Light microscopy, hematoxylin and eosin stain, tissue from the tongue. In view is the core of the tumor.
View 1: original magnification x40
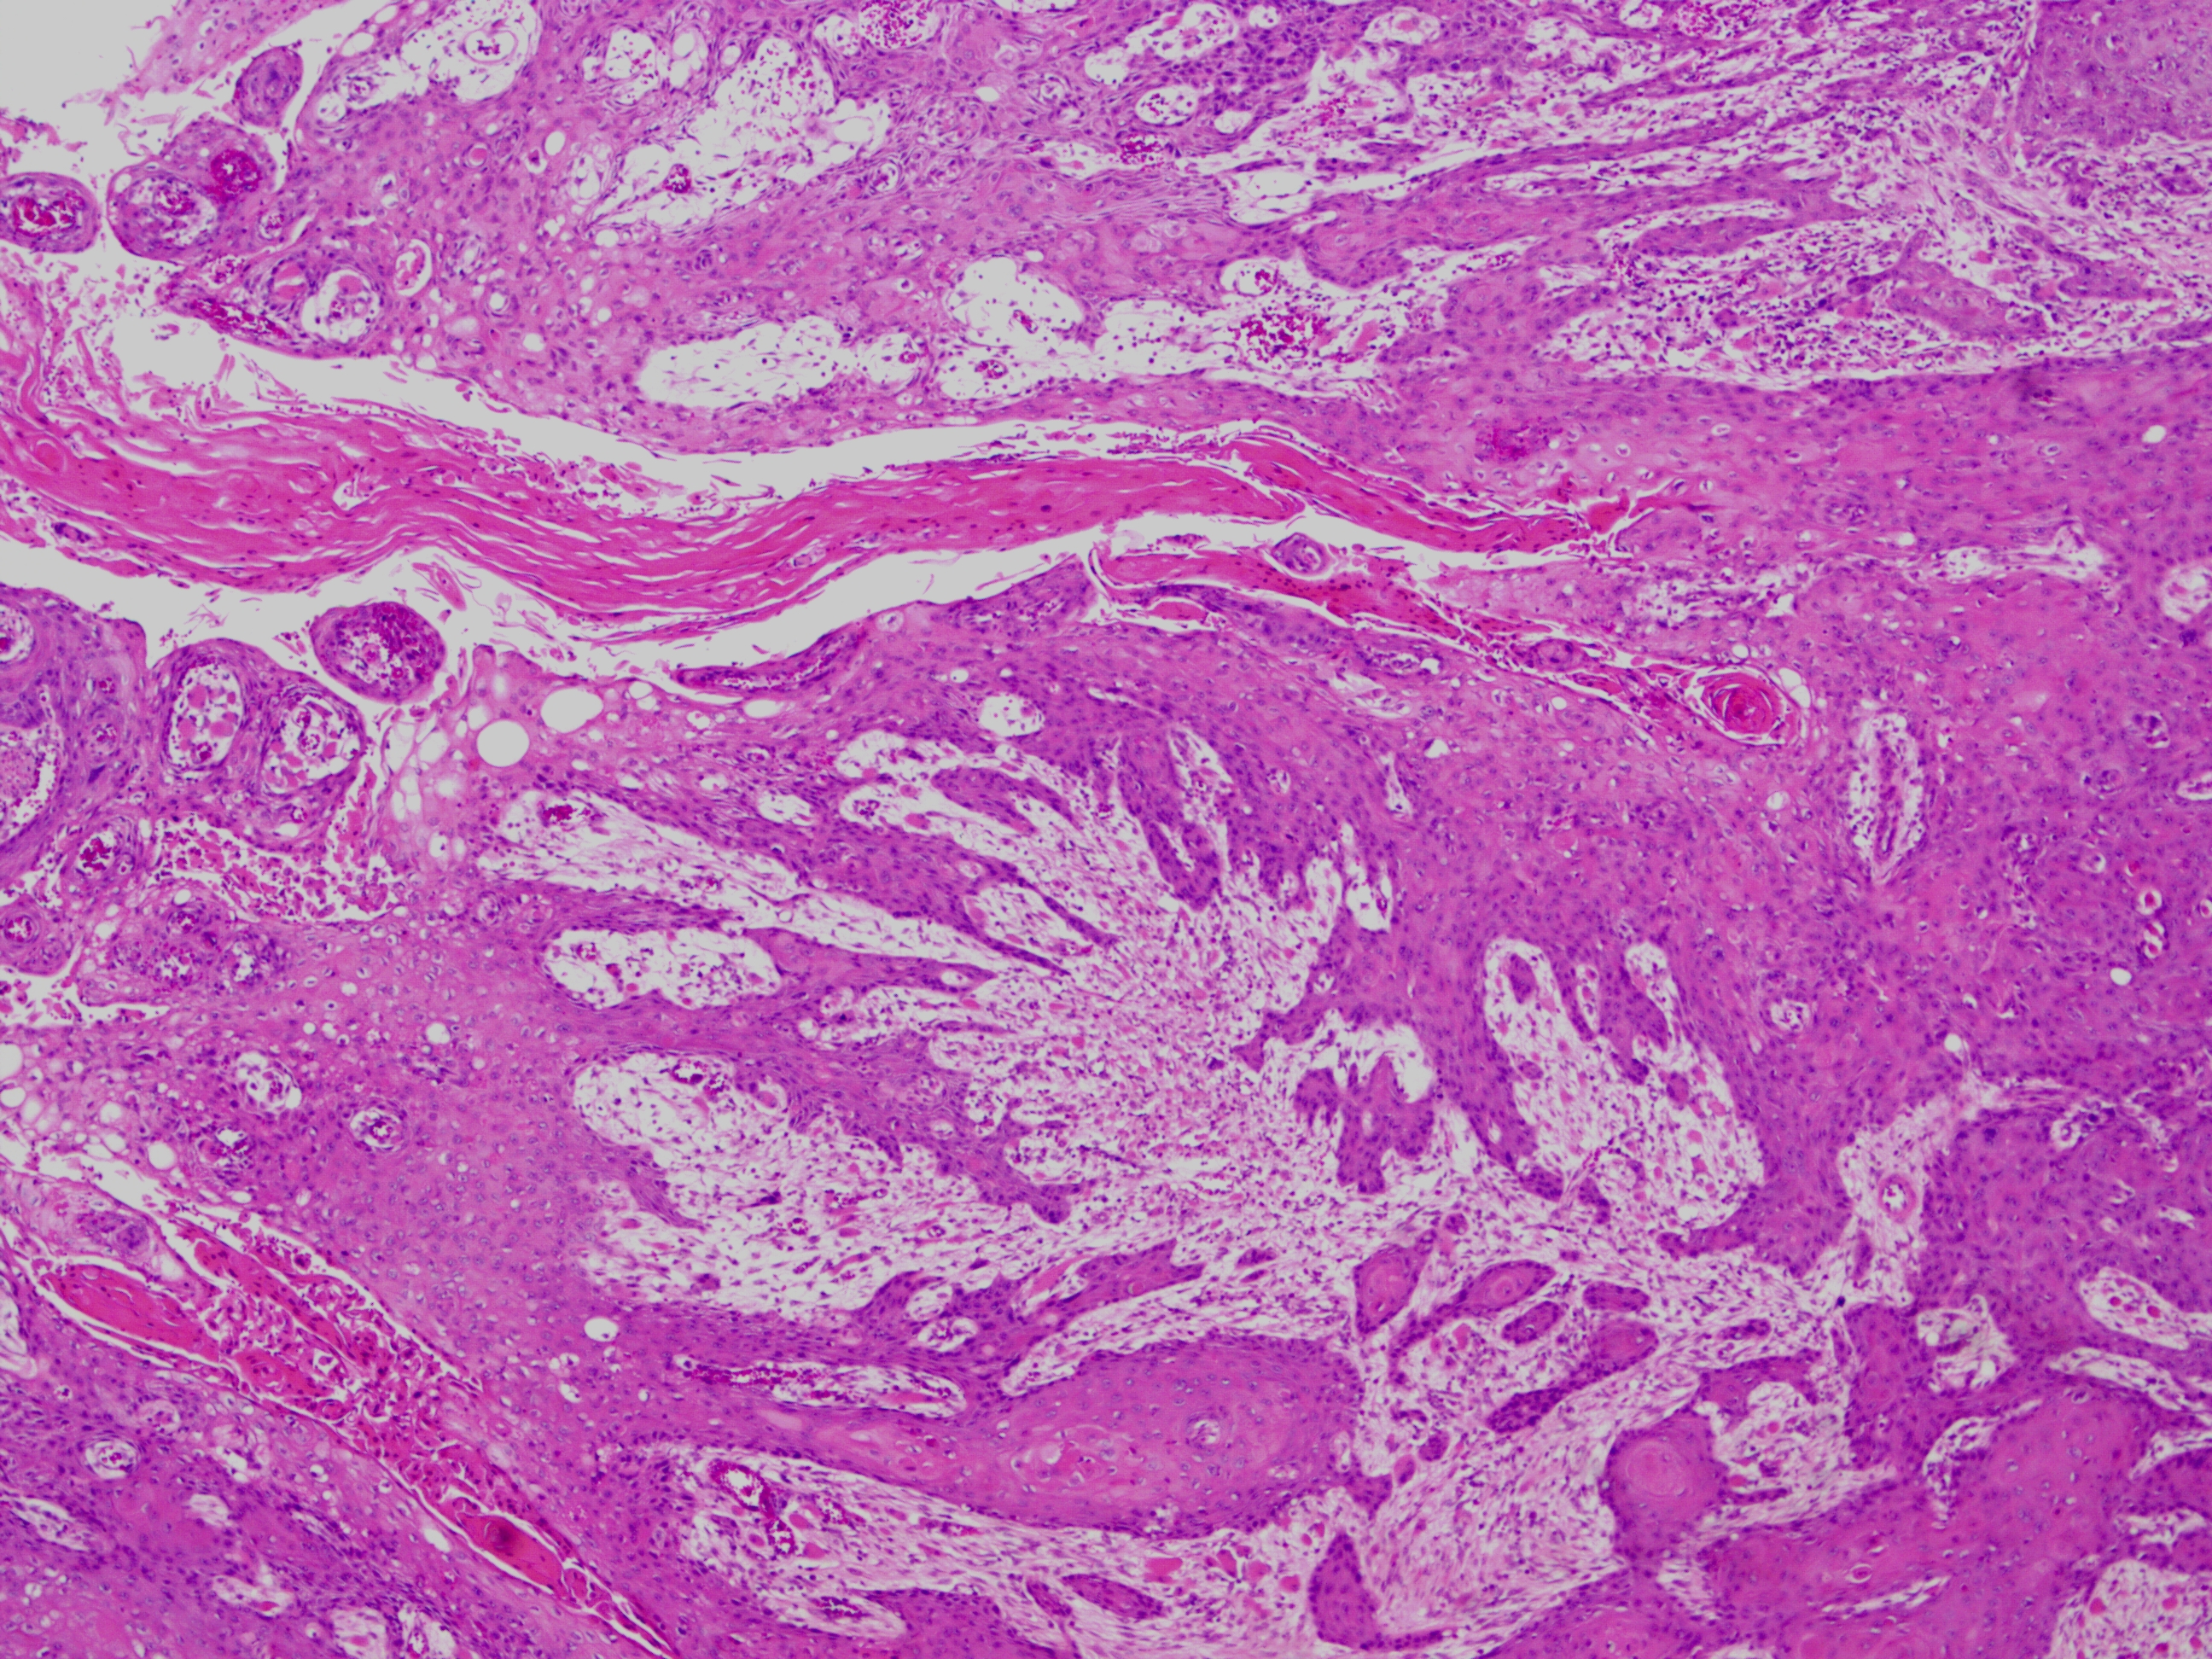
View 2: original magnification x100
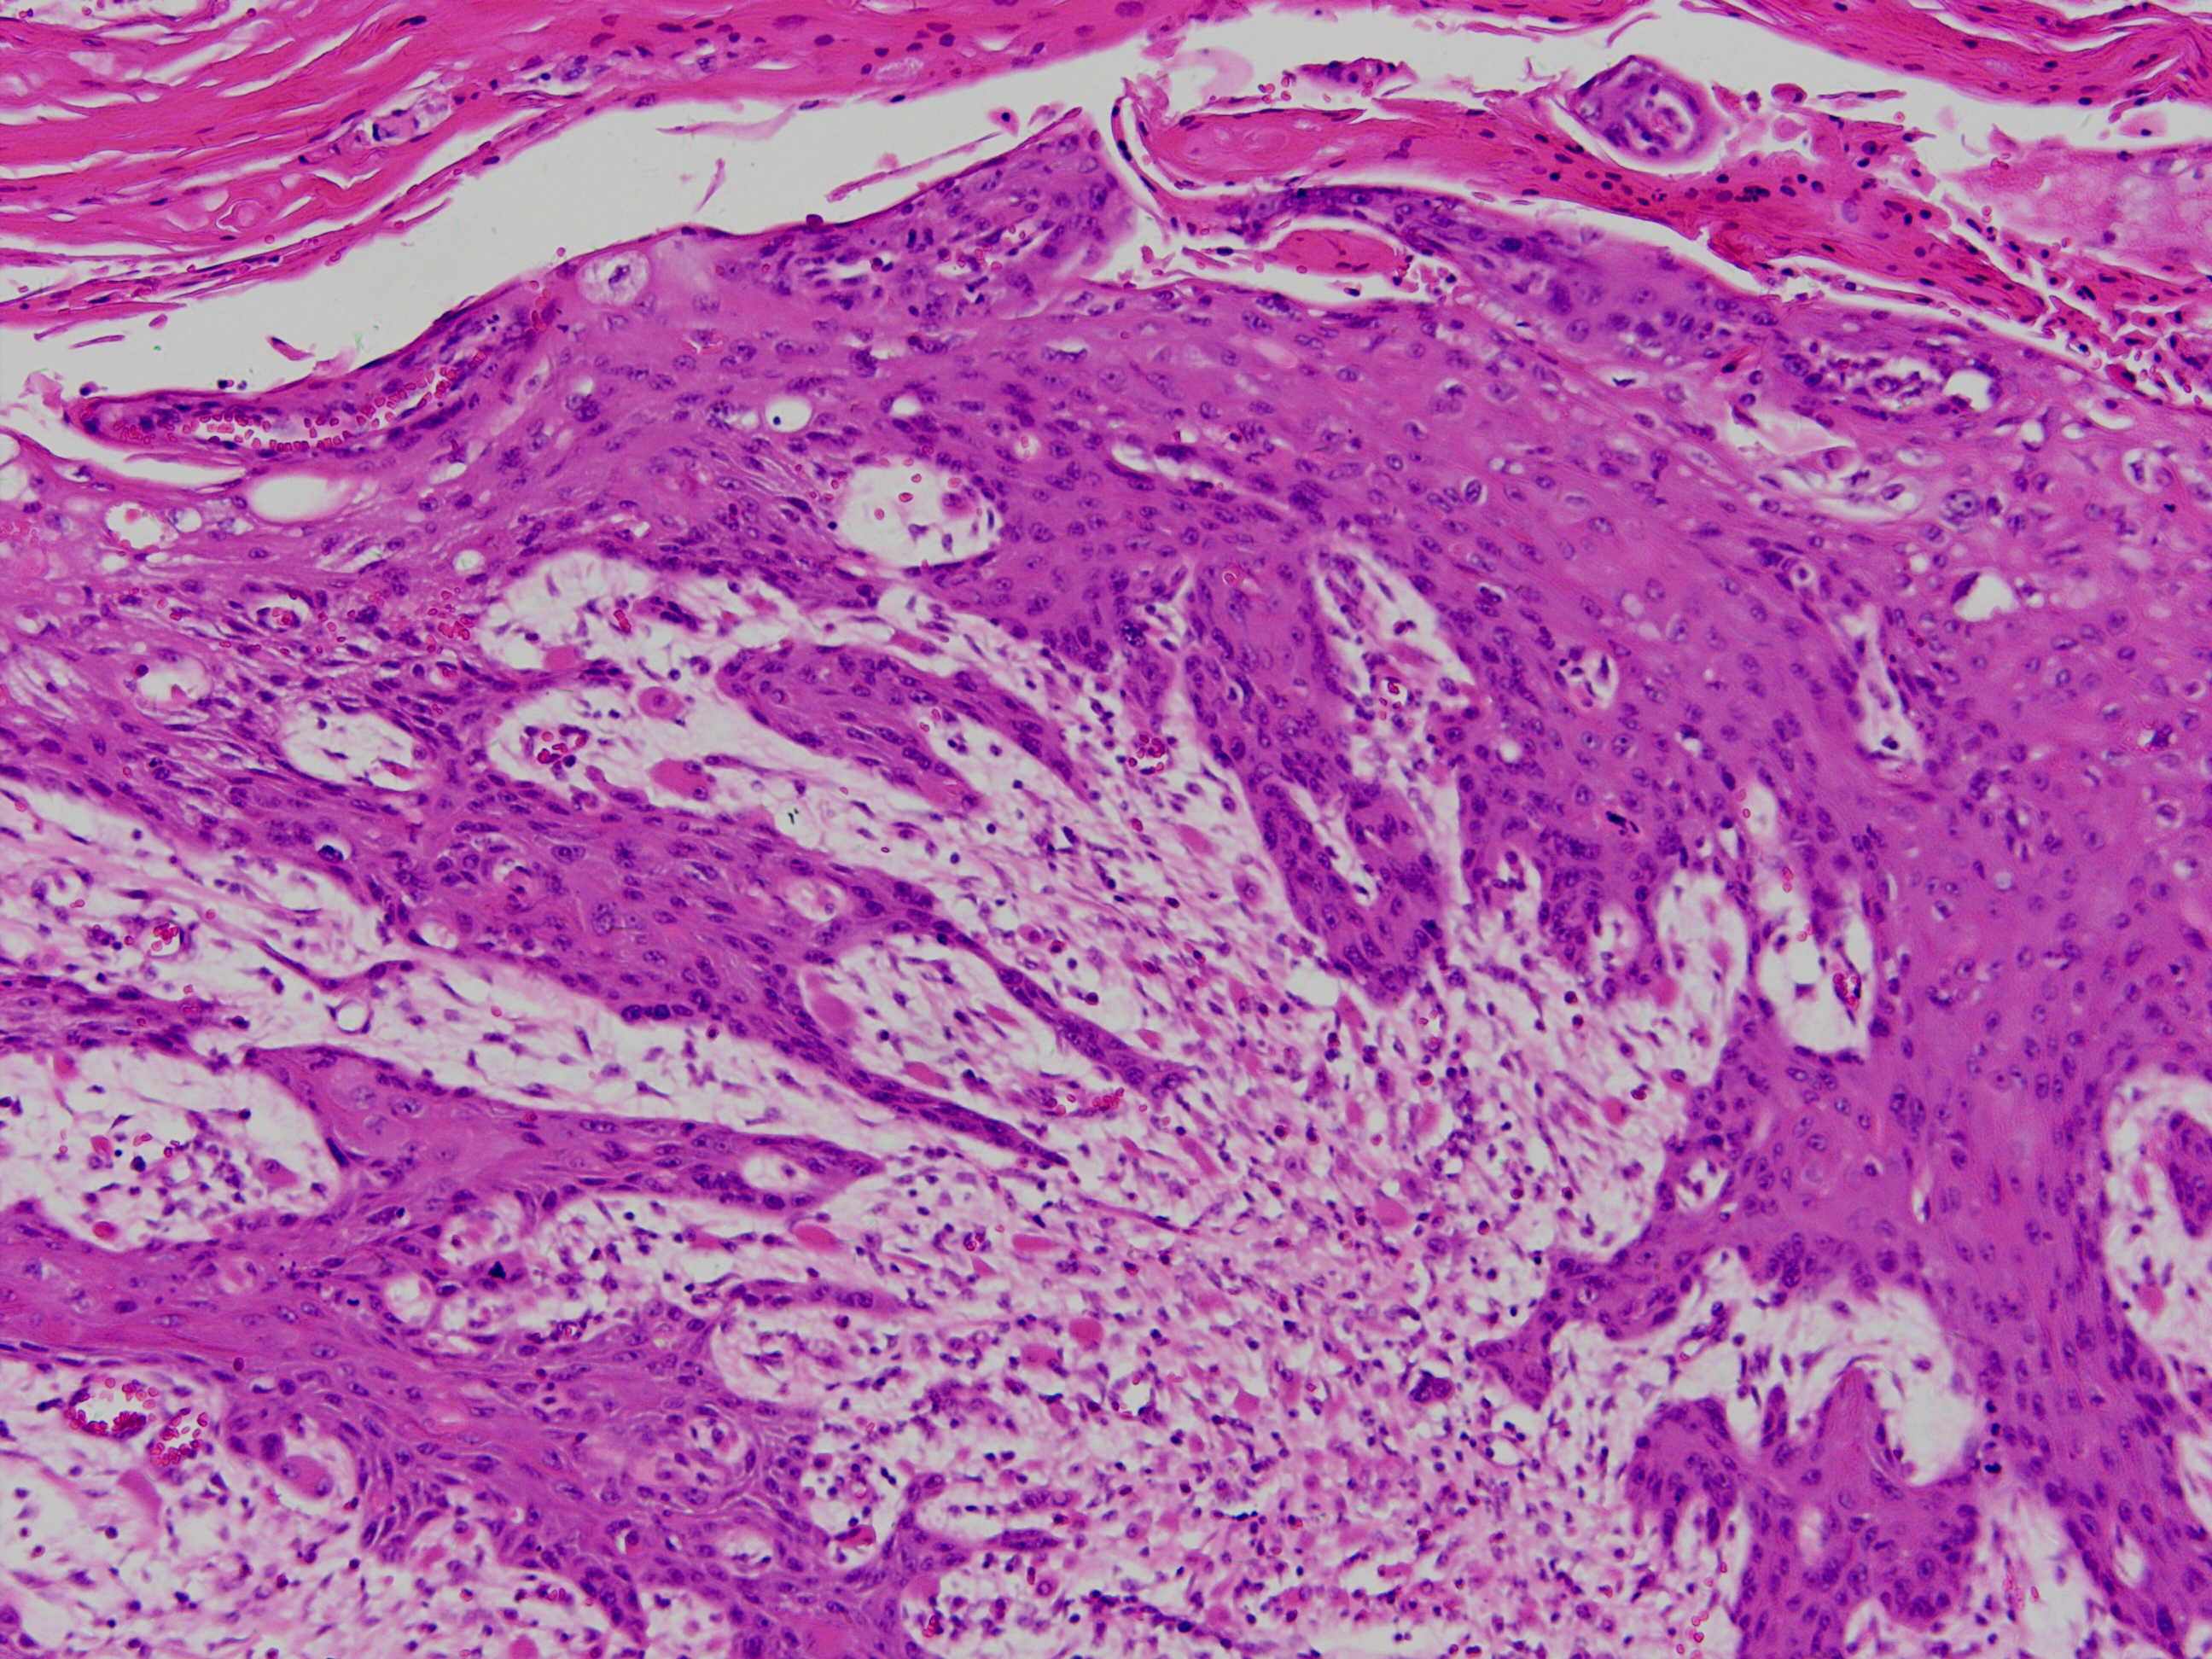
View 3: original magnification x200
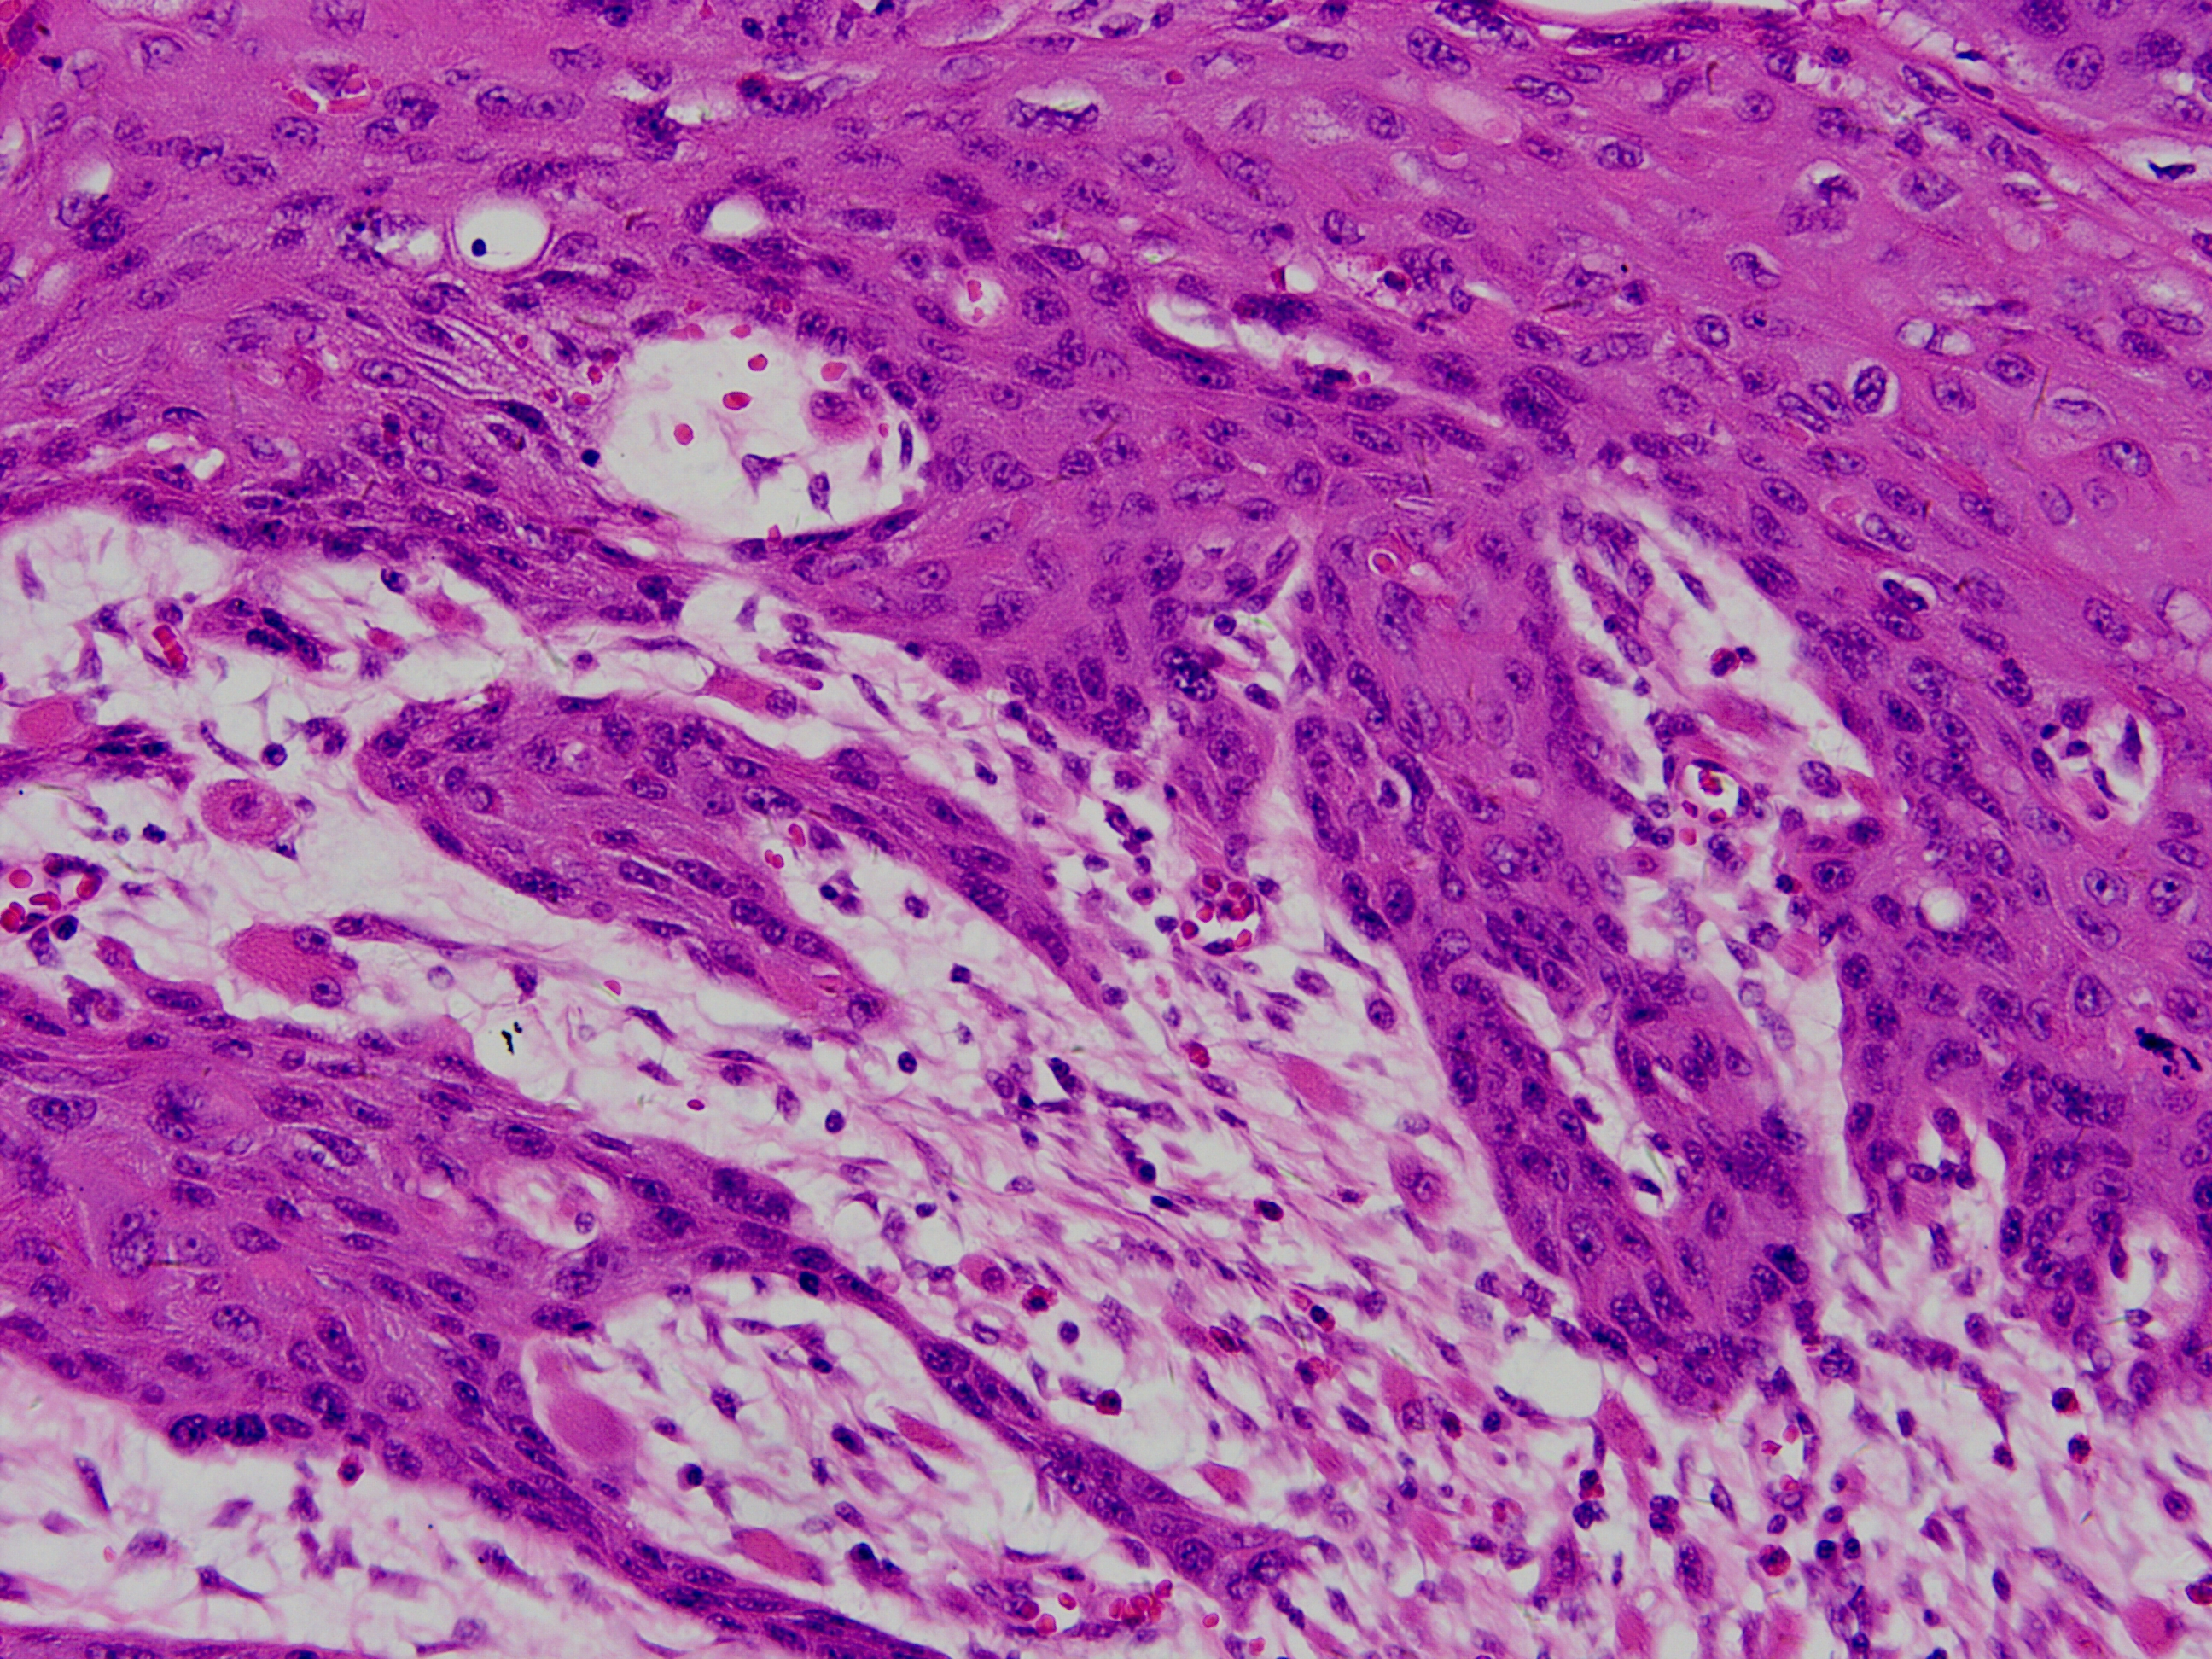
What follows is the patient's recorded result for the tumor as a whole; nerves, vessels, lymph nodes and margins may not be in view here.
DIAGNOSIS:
Moderately differentiated squamous cell carcinoma of the tongue.
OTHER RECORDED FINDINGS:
The patient's record lists perineural invasion. The record does not list vascular invasion or lymph node metastasis. The surgical margin was recorded as negative.